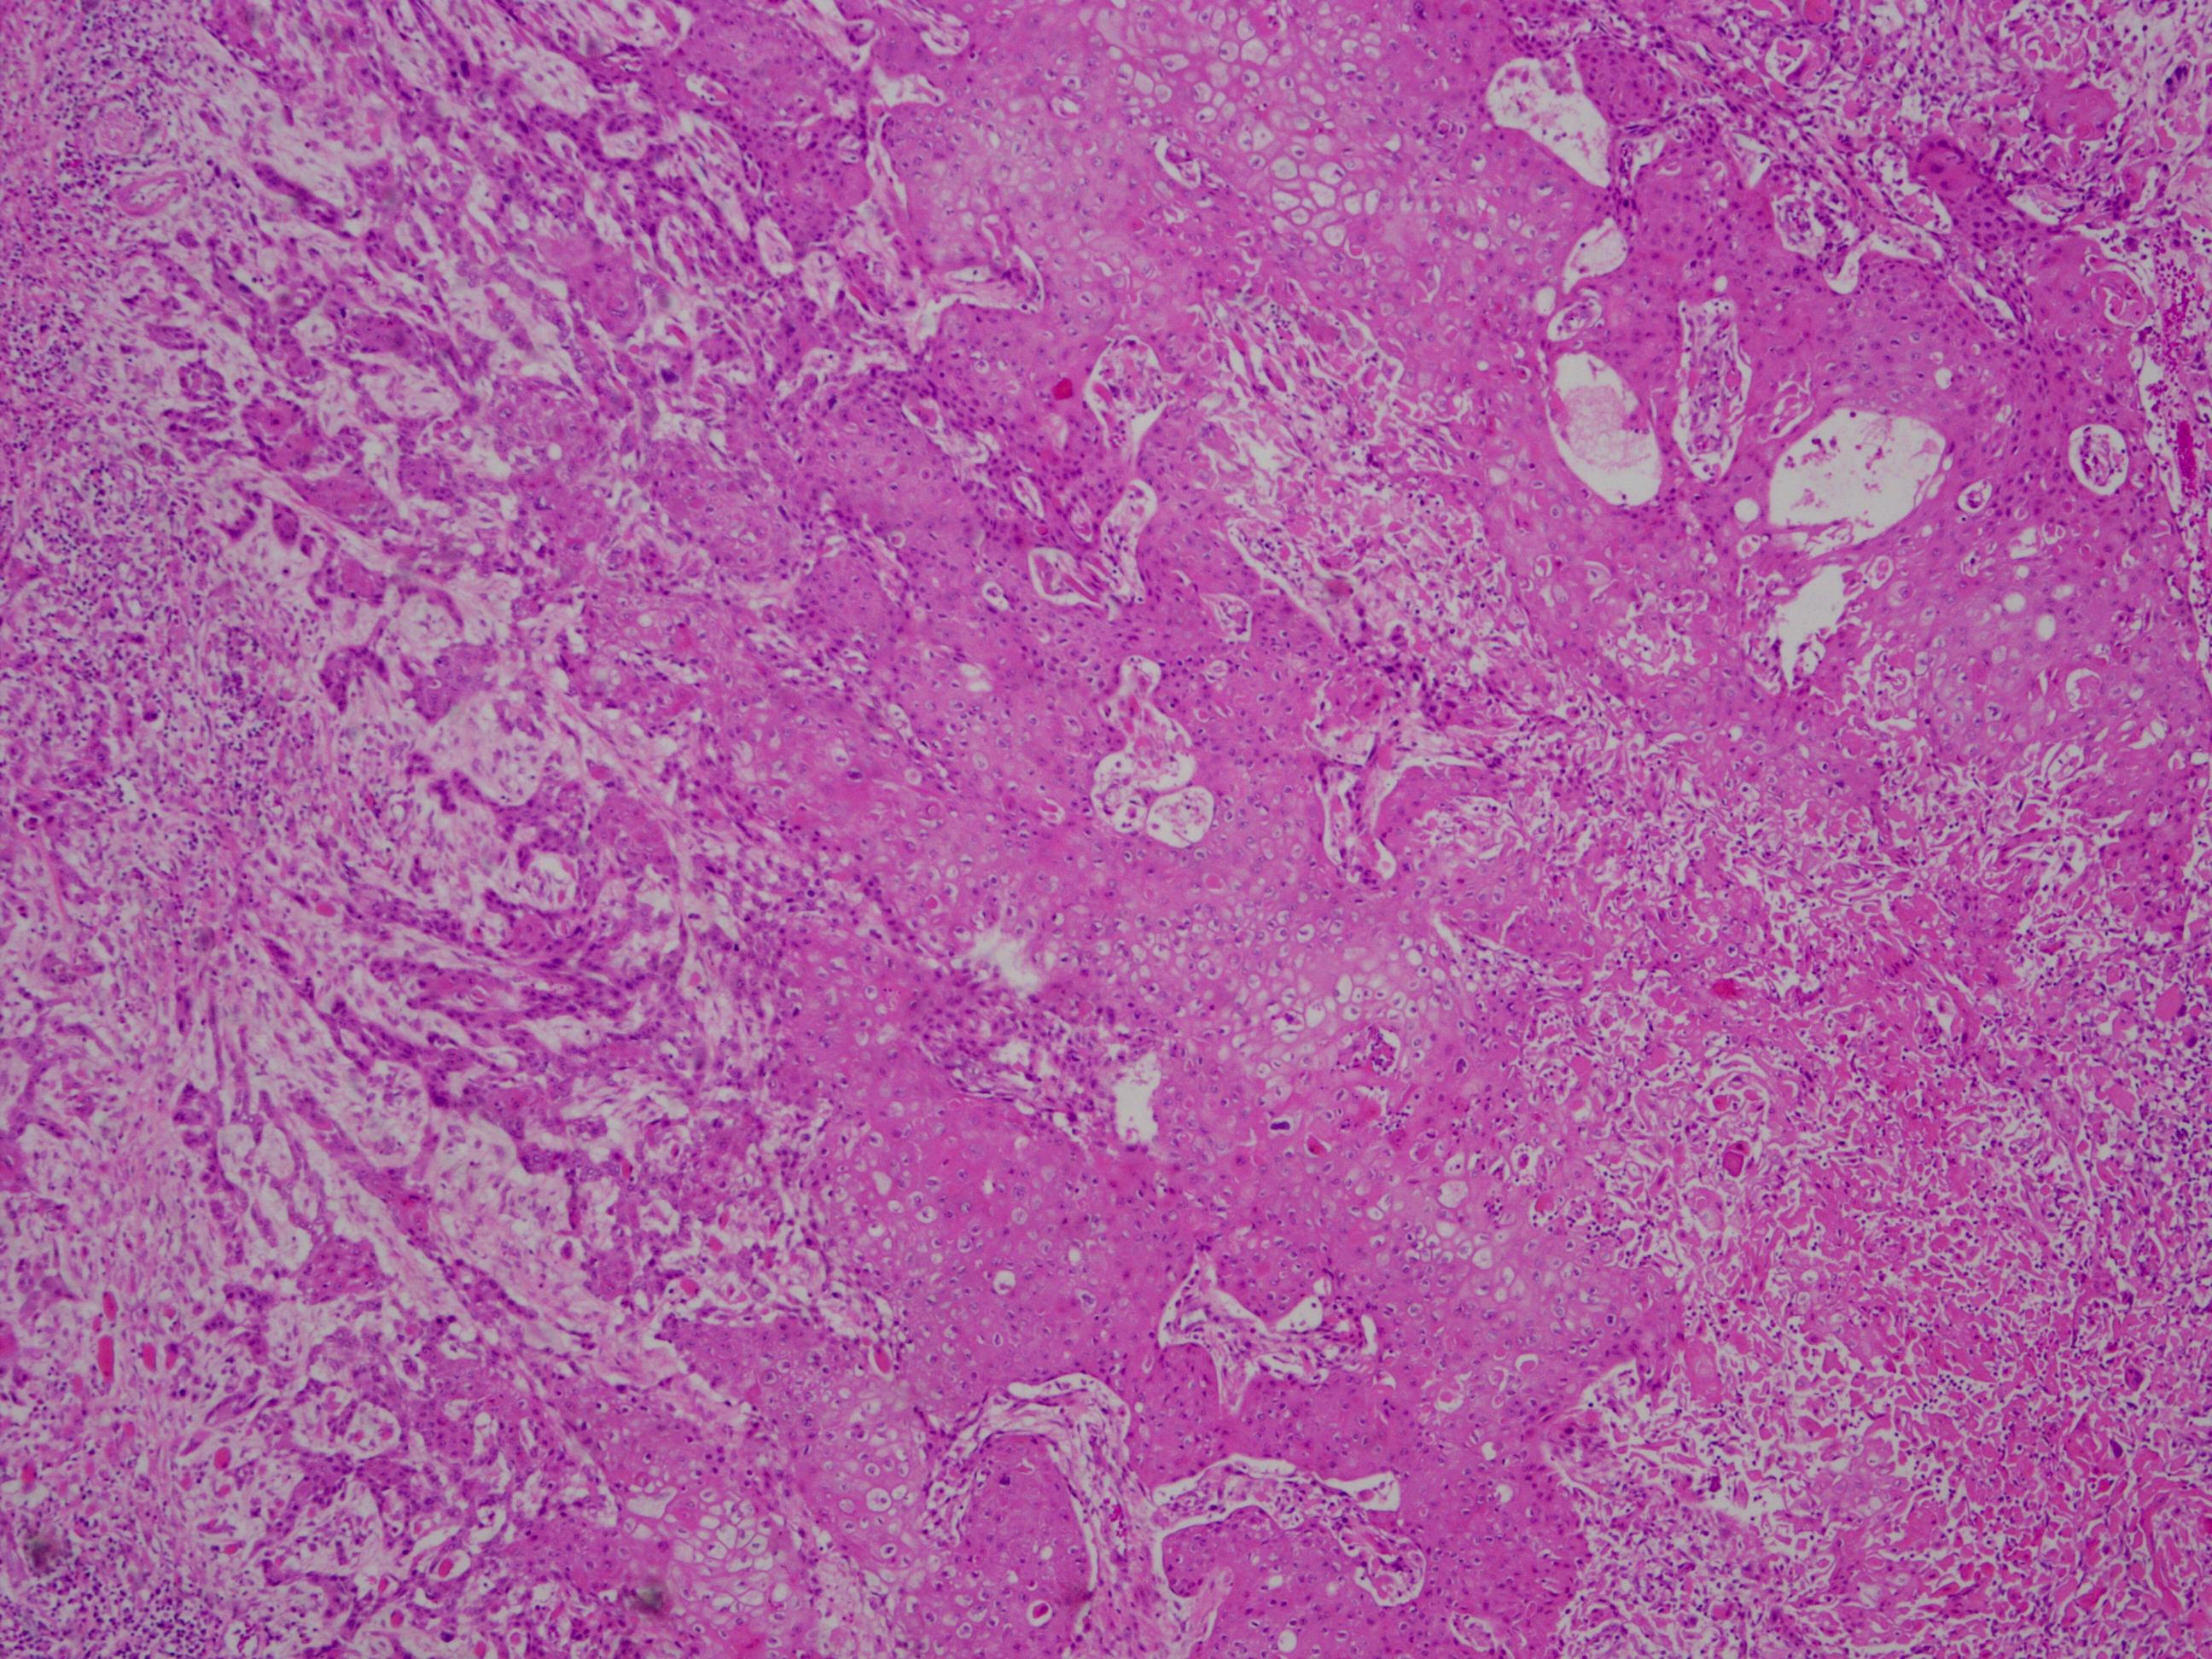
(H&E, 4x objective)
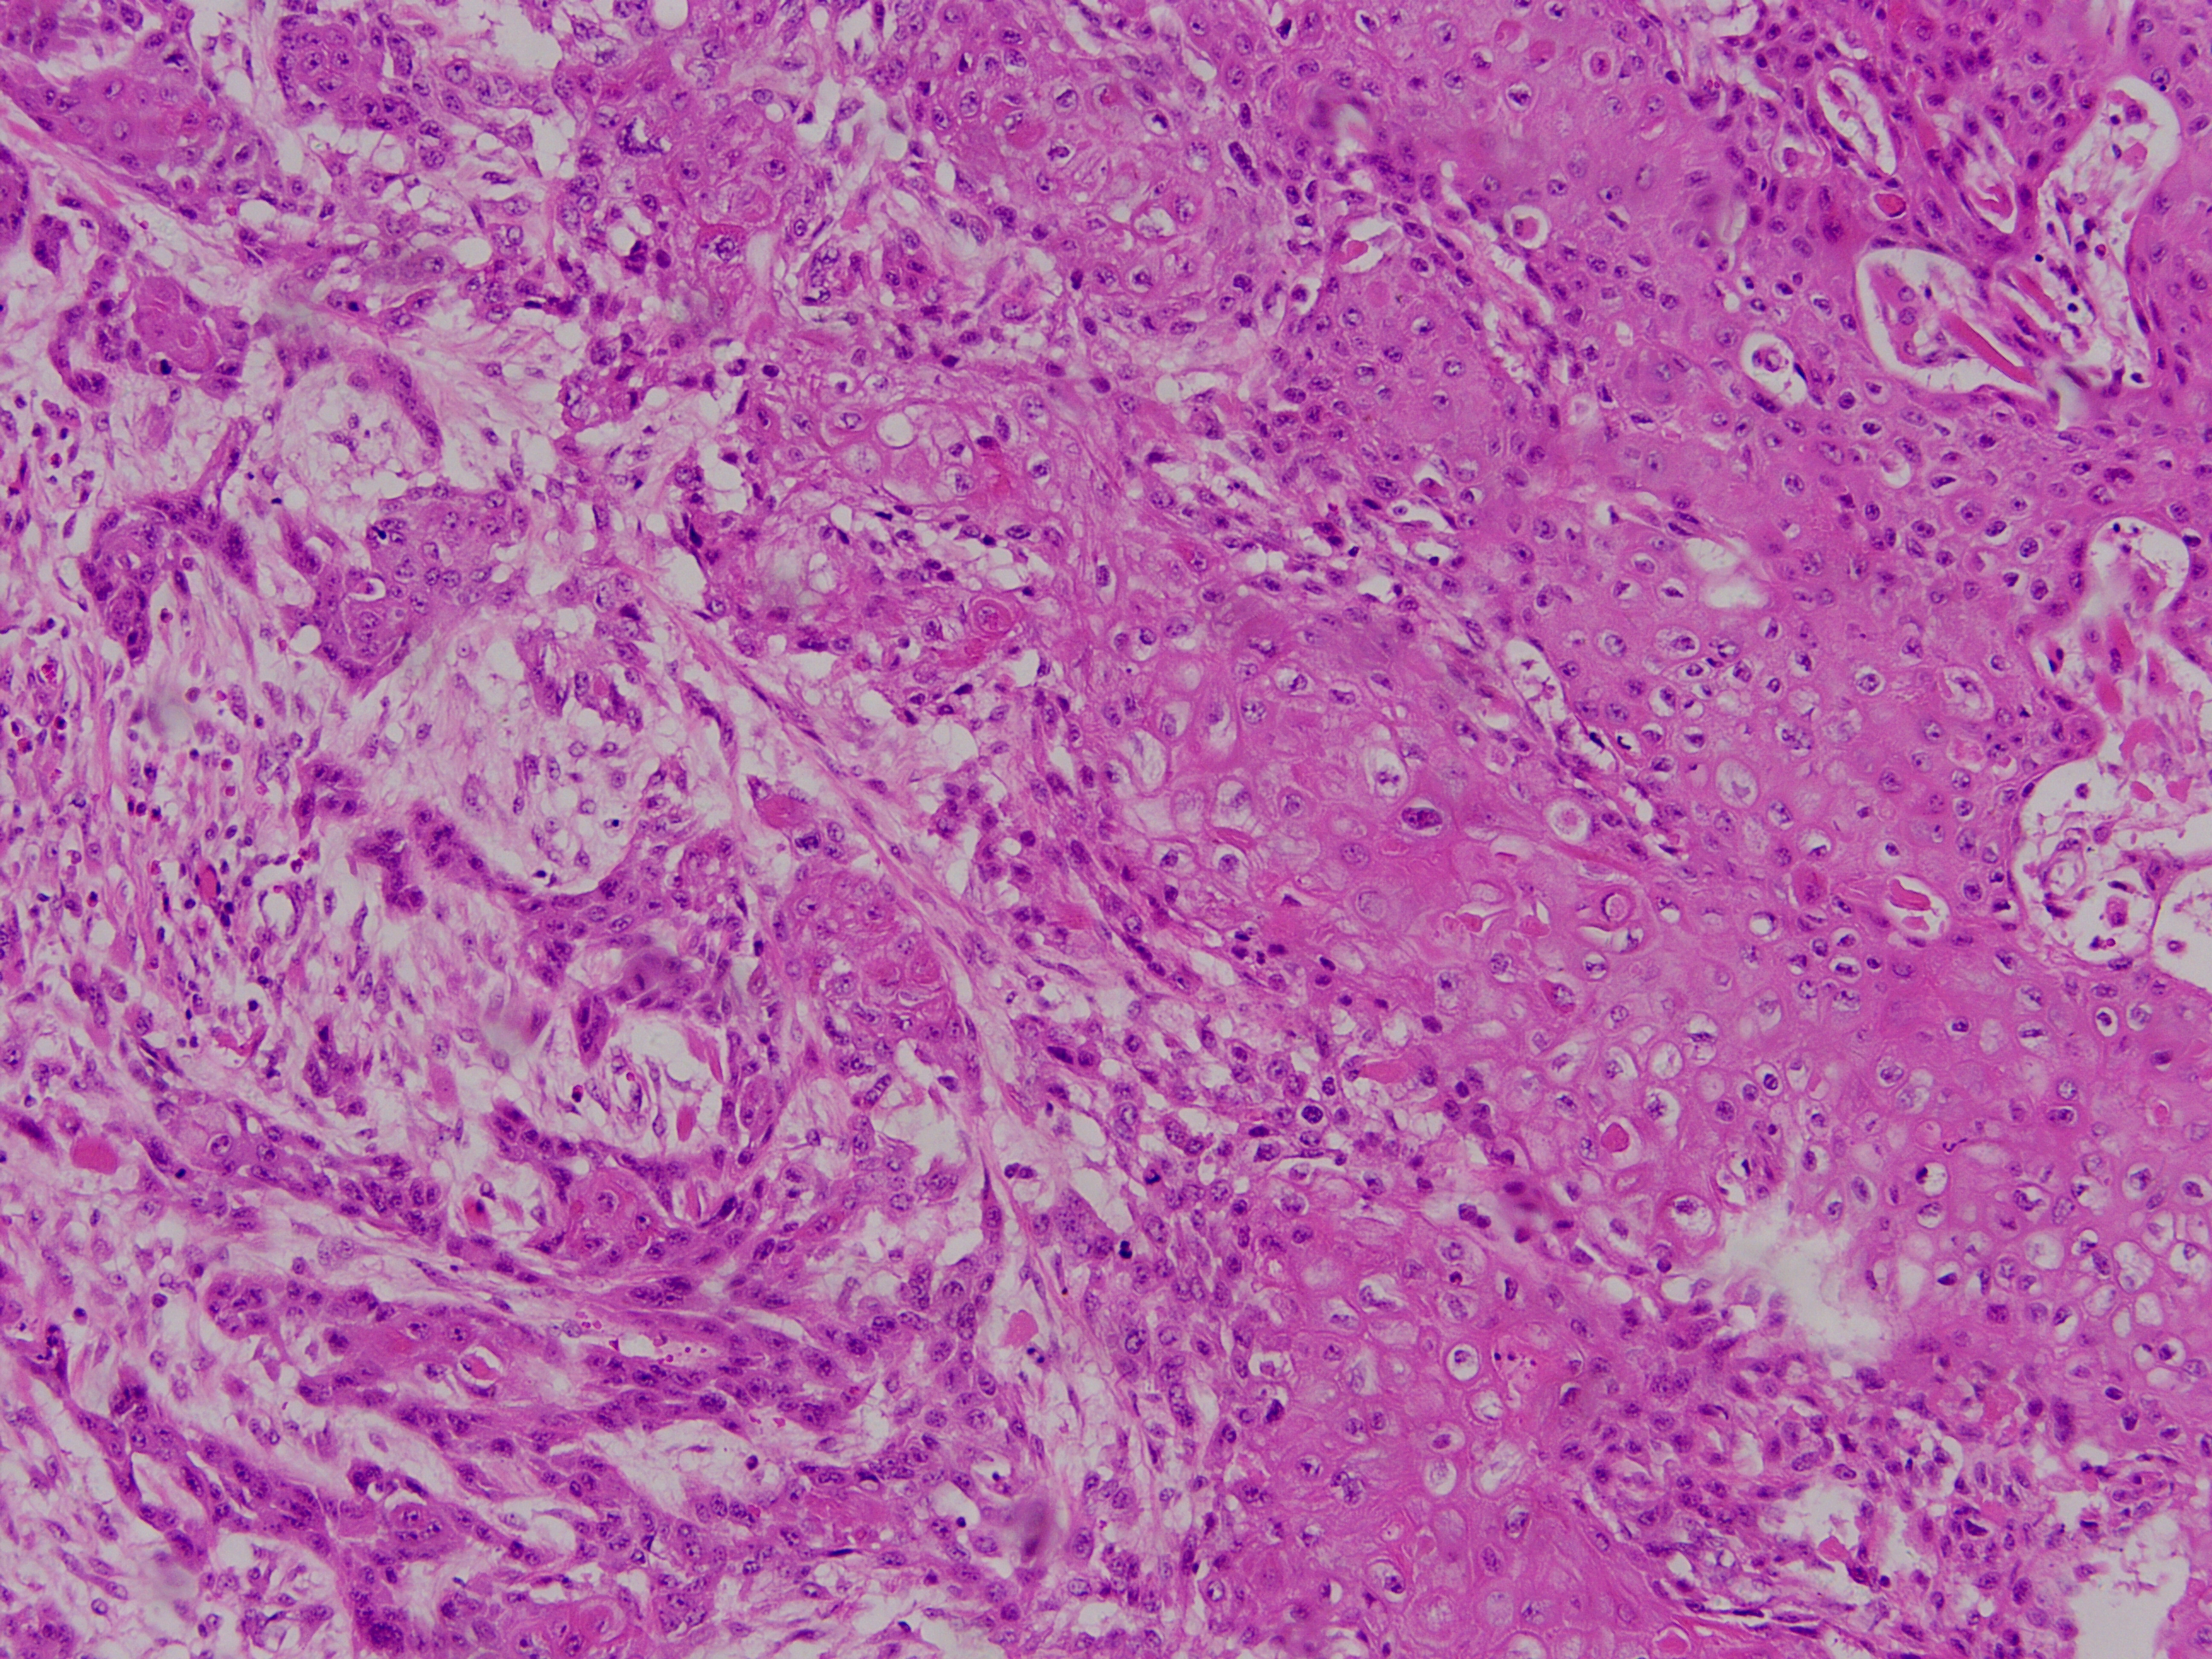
(H&E, 10x objective)
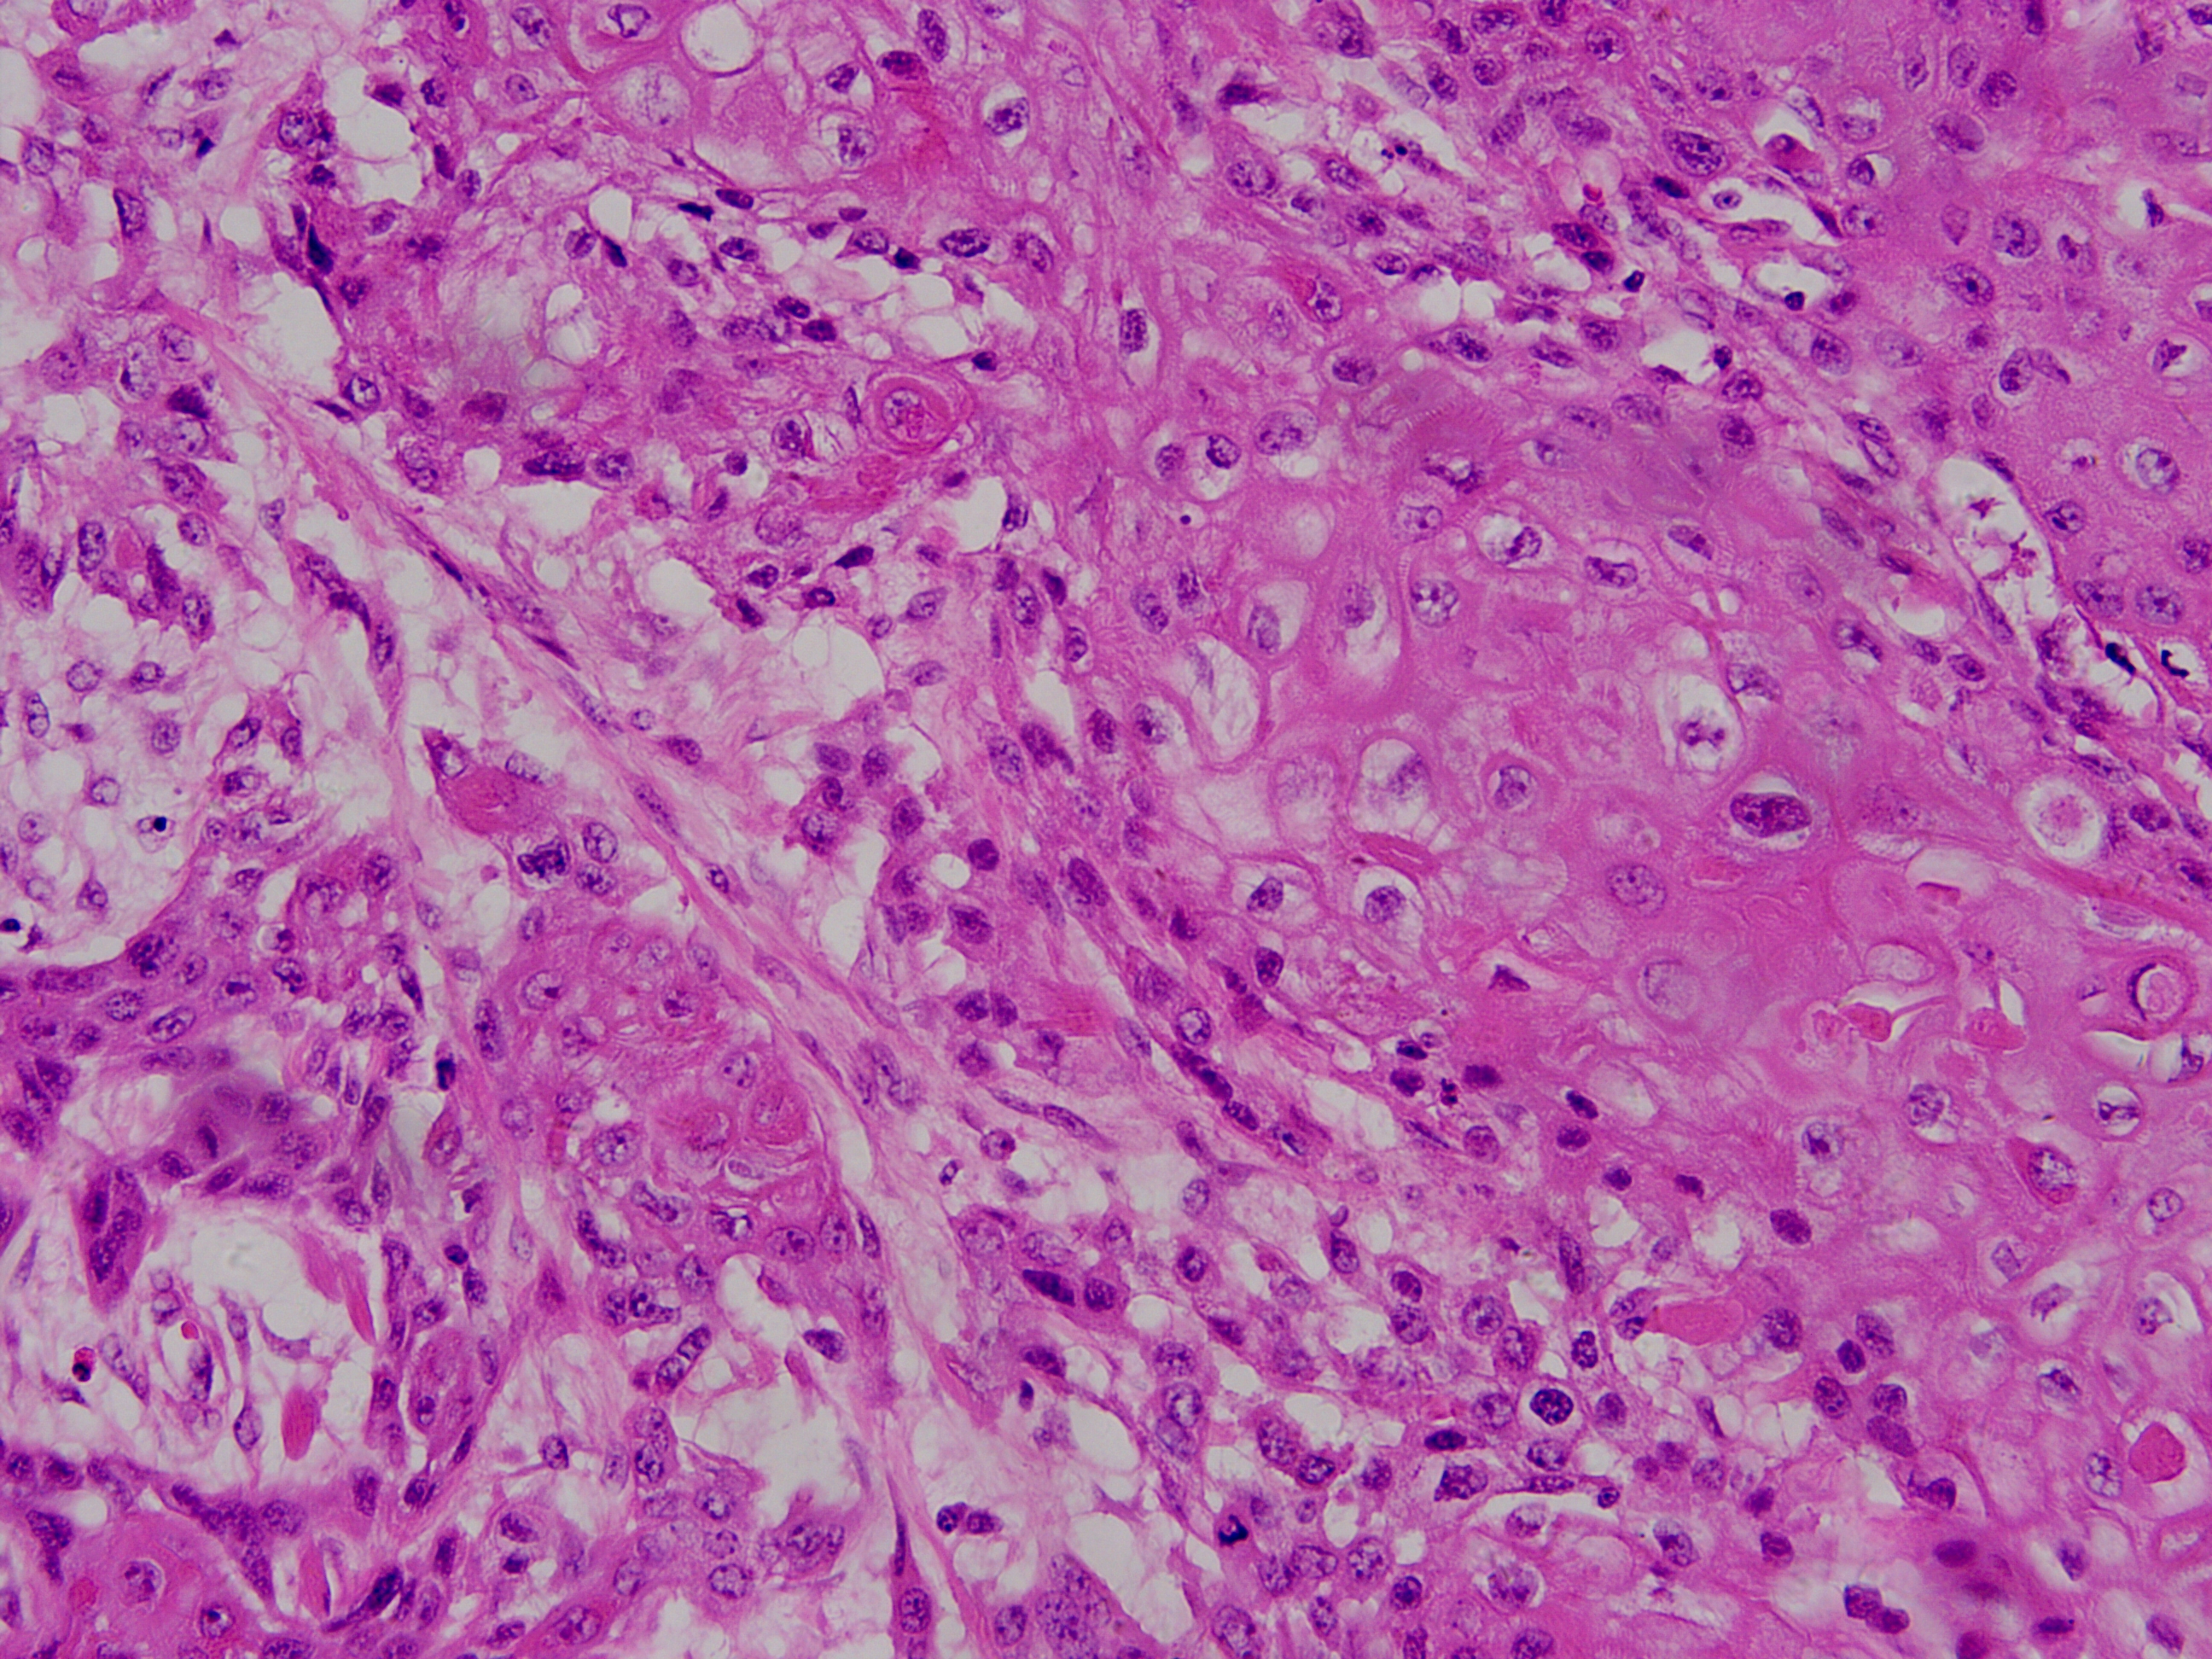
(H&E, 20x objective)
H&E-stained tissue from a patient who had surgery for a lesion of the buccal mucosa. The photos show the center of the lesion.
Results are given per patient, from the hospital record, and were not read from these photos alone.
Diagnosis: squamous cell carcinoma
Differentiation: moderately differentiated
Perineural invasion (PNI): not recorded
Vascular invasion: present
Regional lymph node metastasis: present
Surgical margin: negative